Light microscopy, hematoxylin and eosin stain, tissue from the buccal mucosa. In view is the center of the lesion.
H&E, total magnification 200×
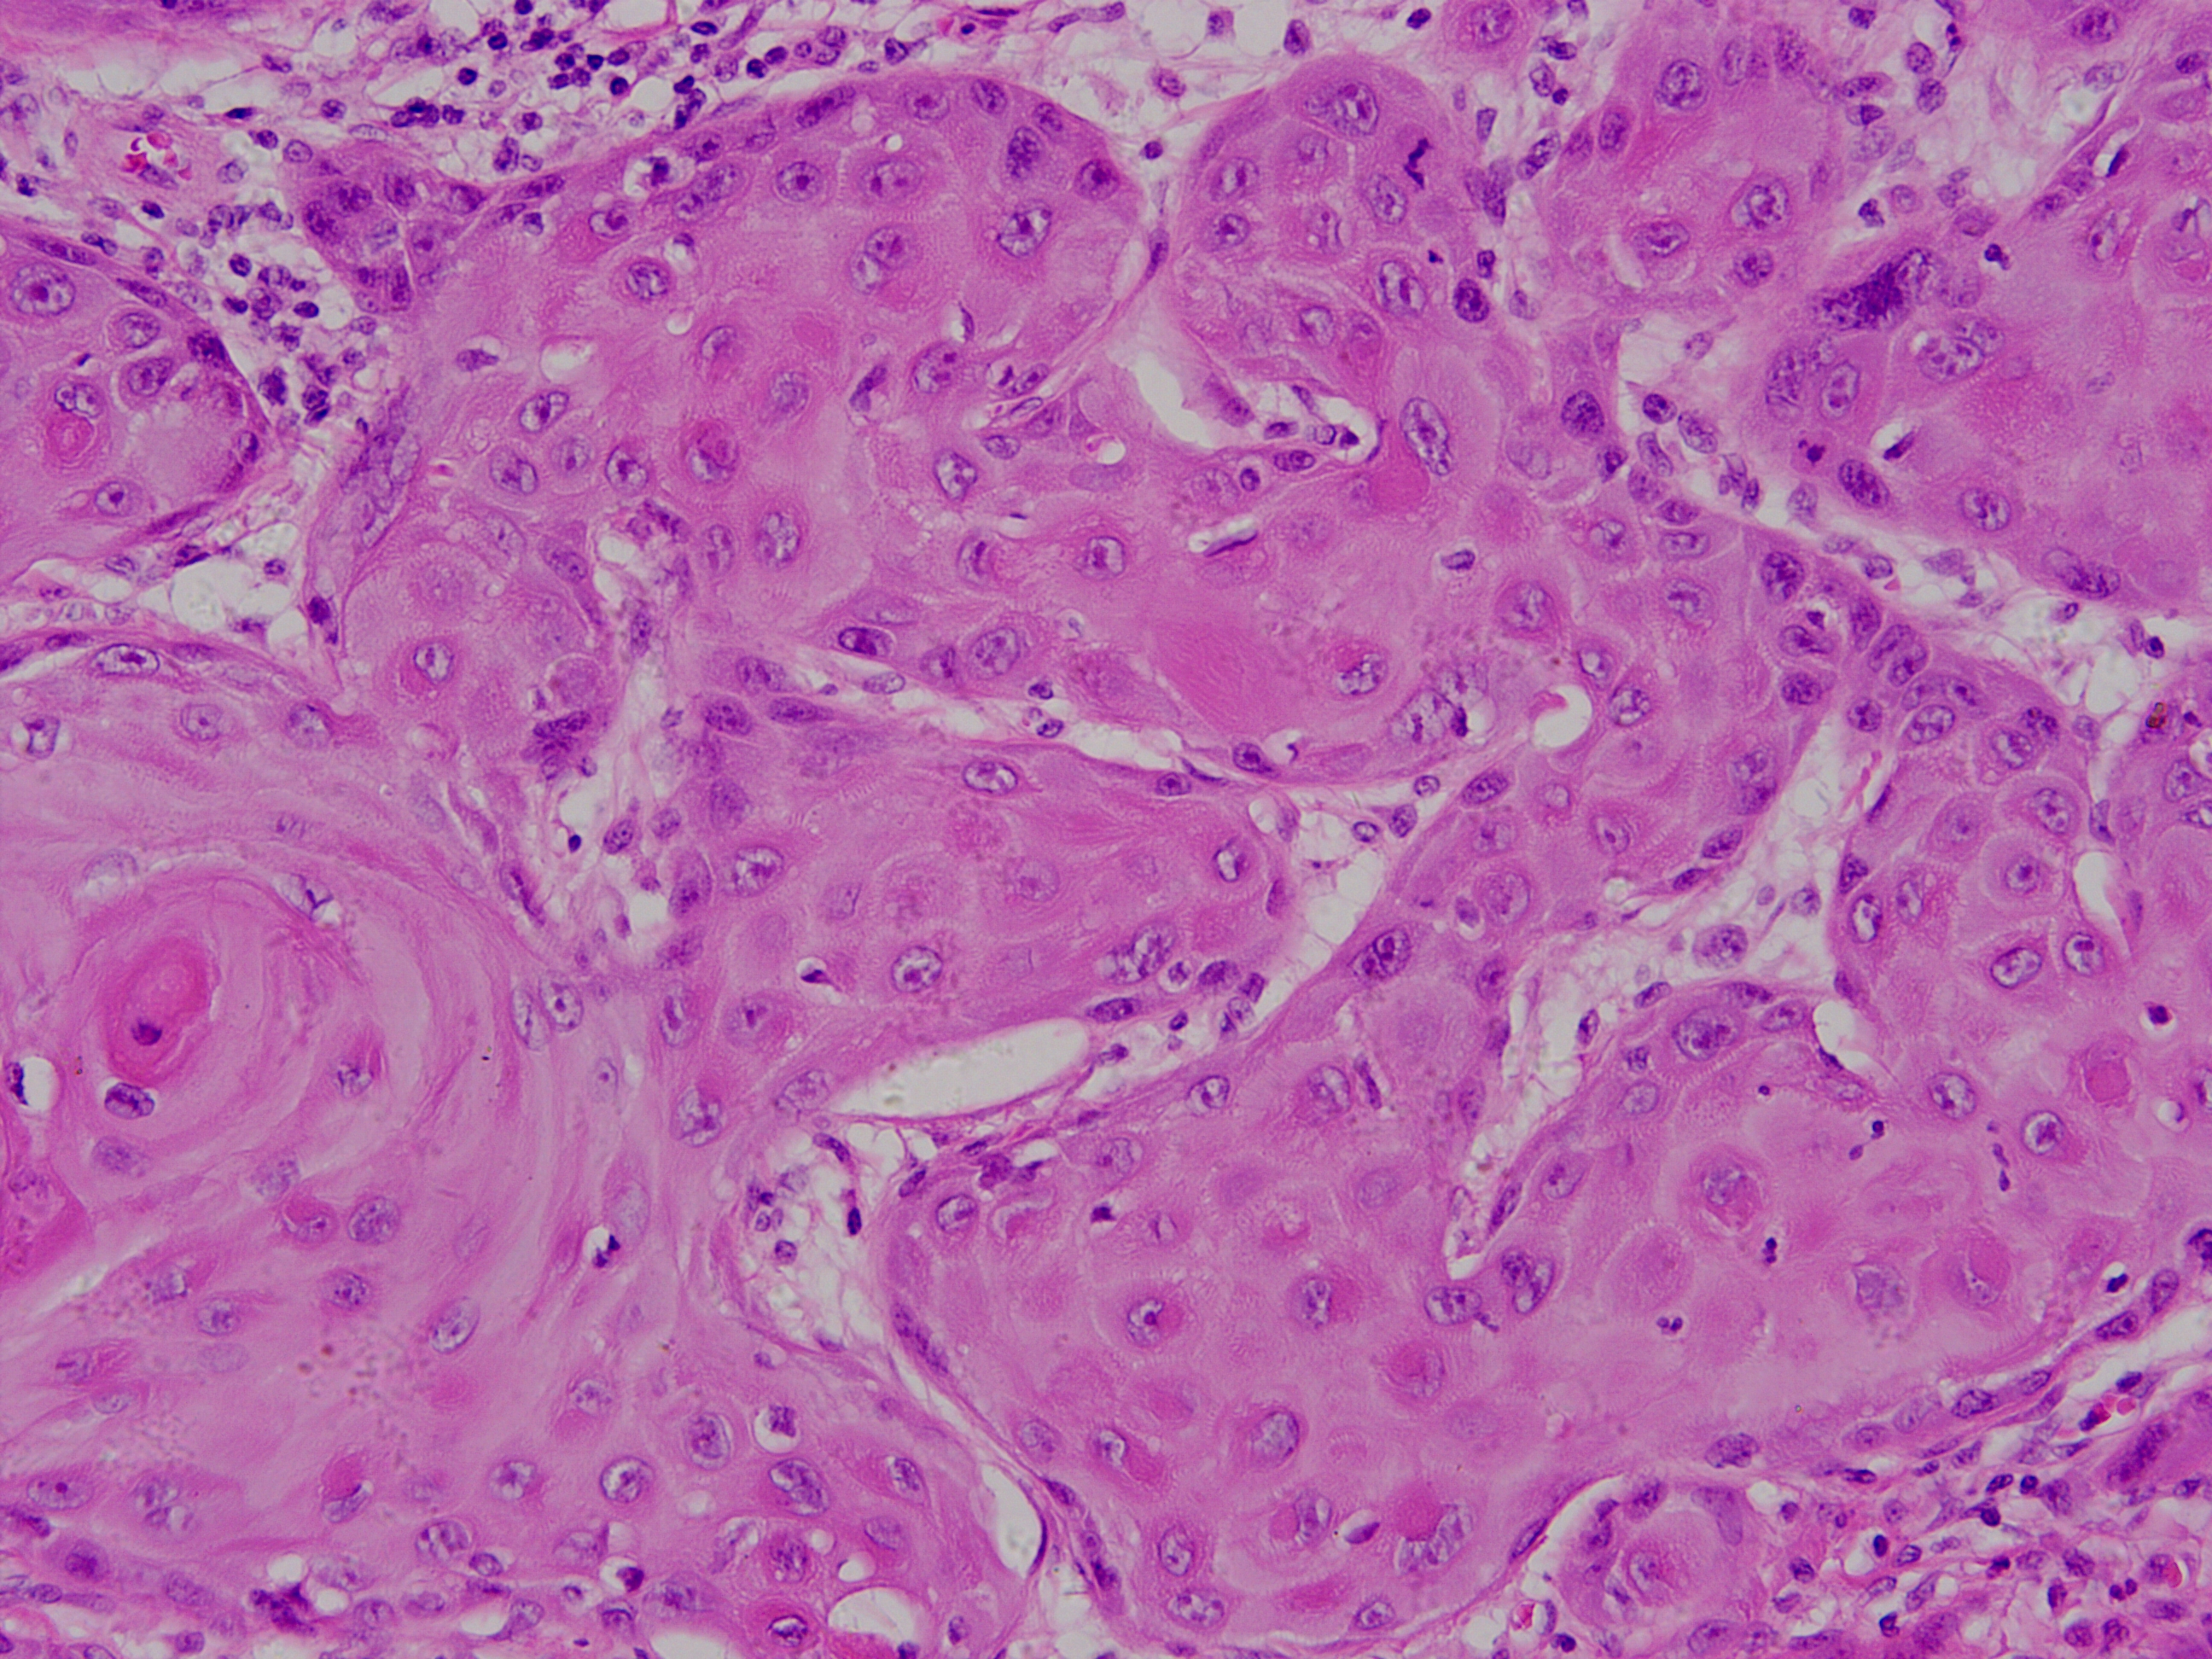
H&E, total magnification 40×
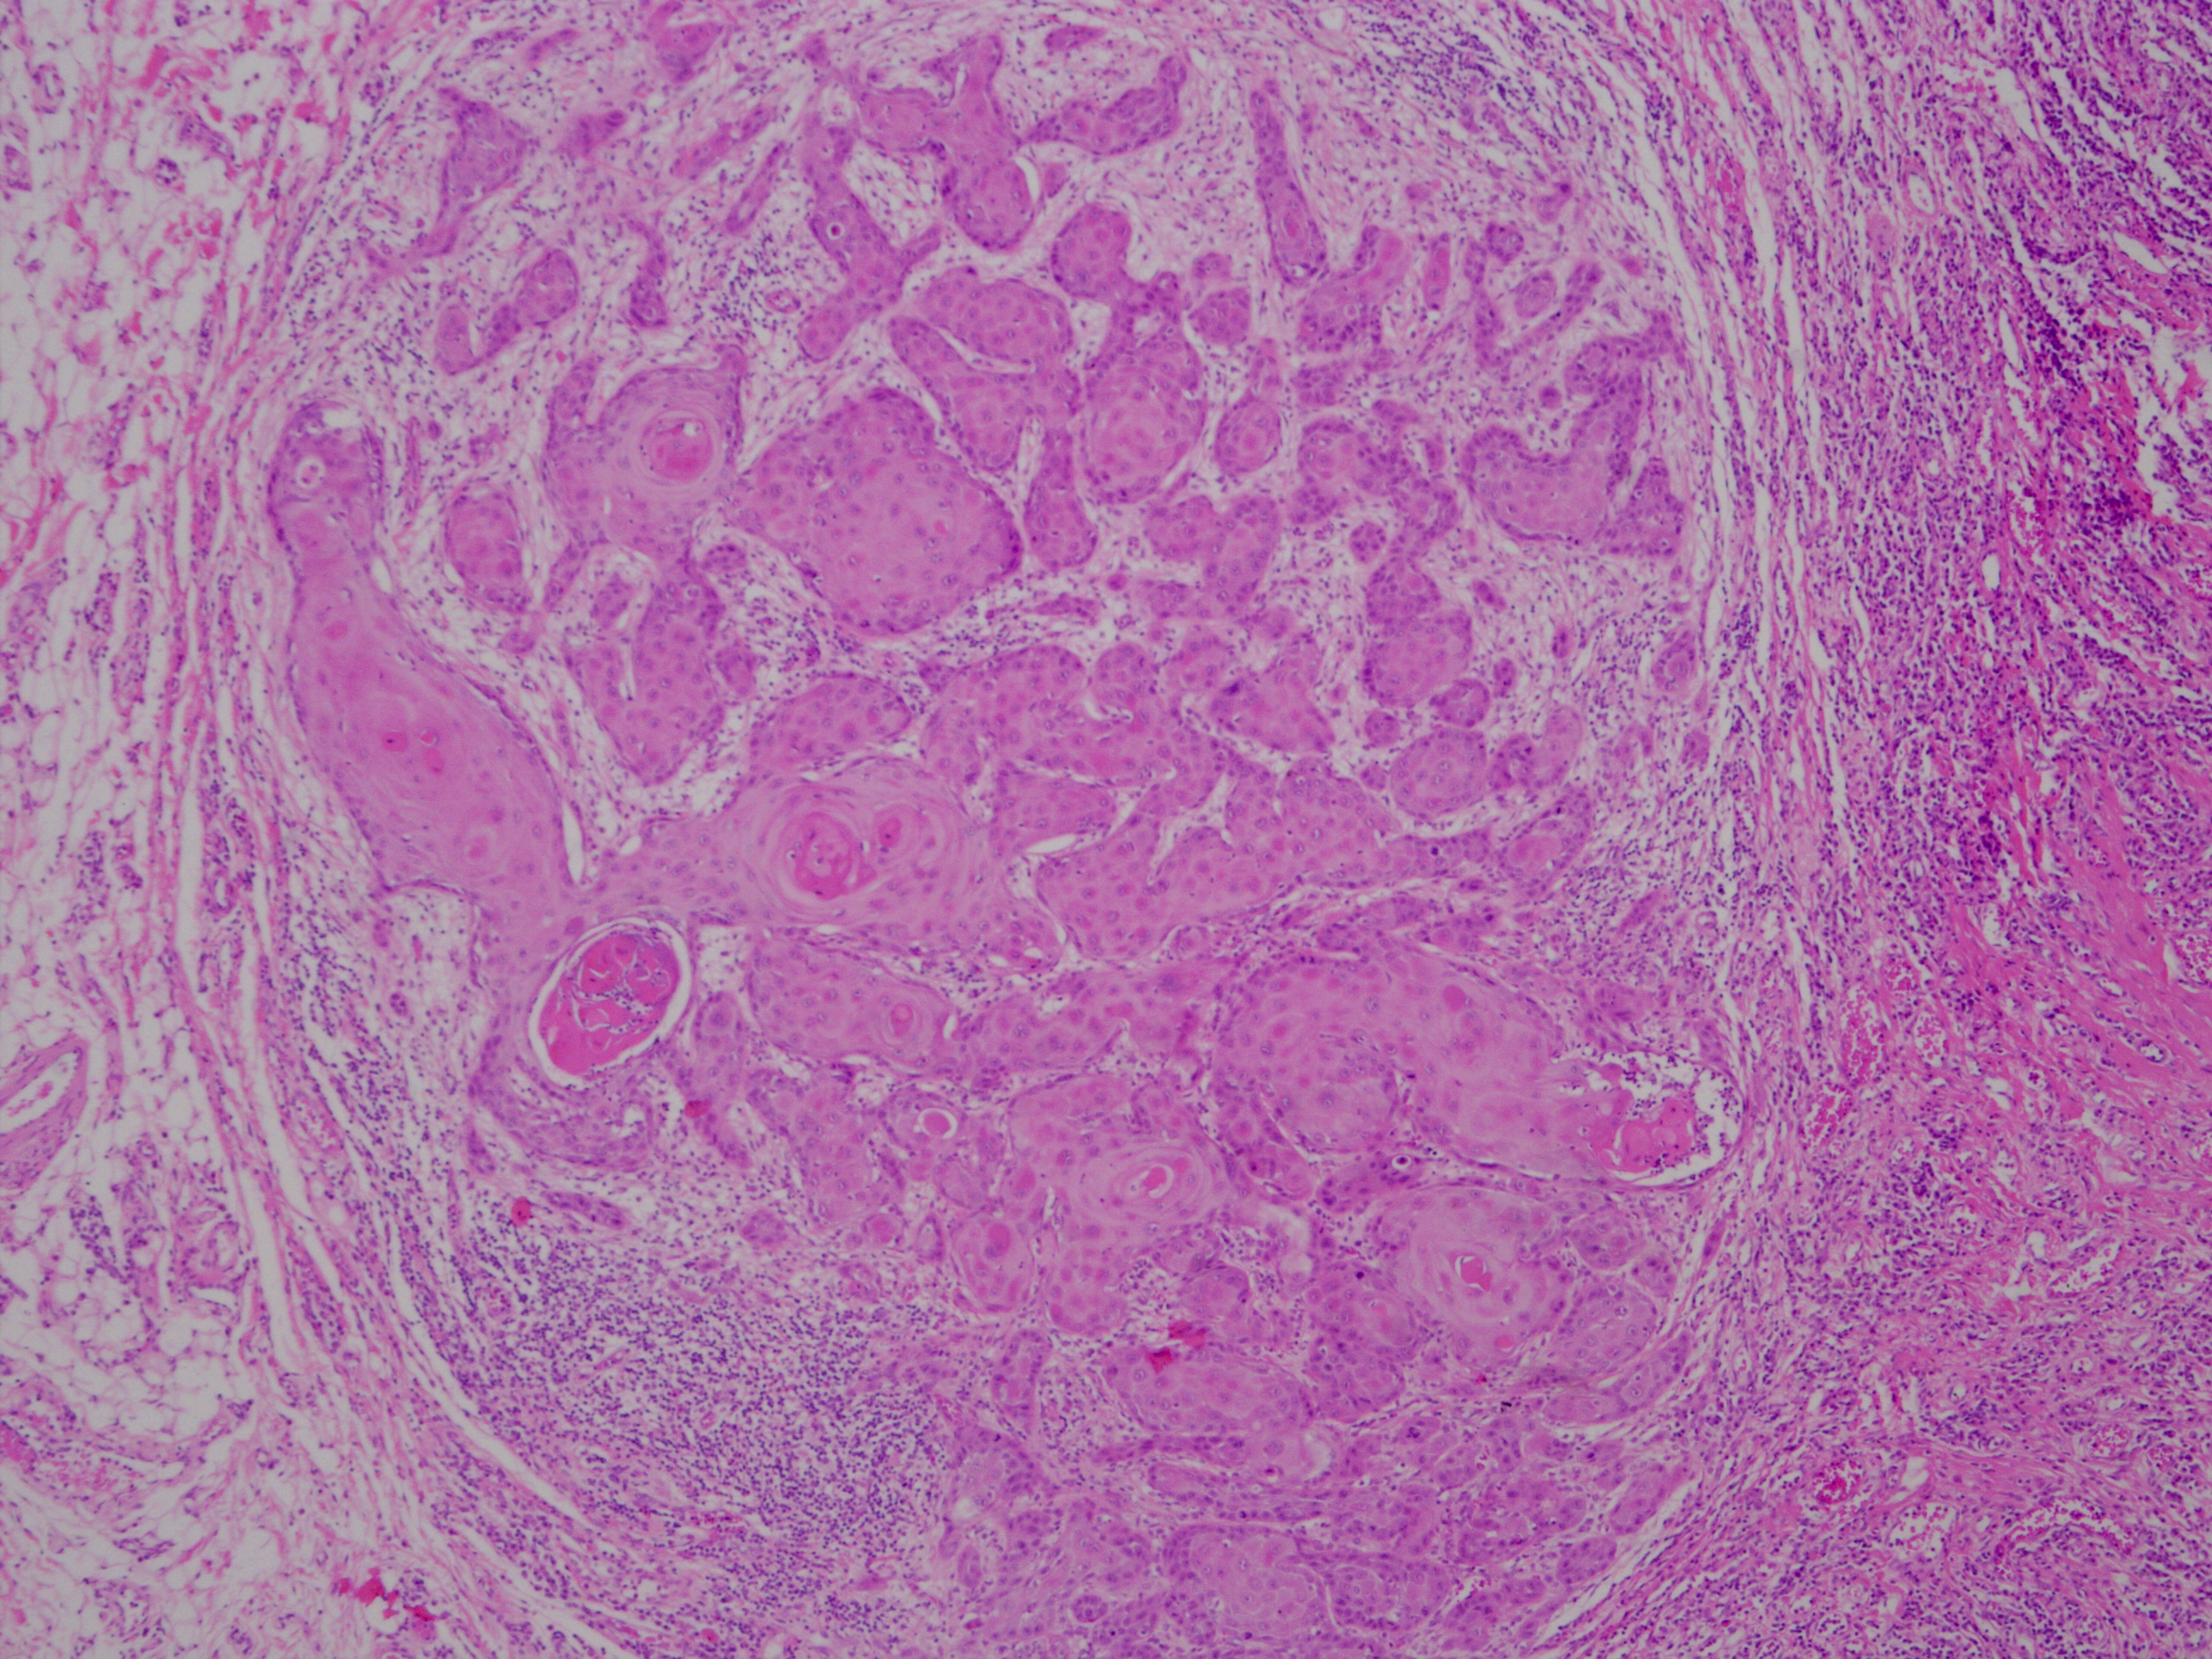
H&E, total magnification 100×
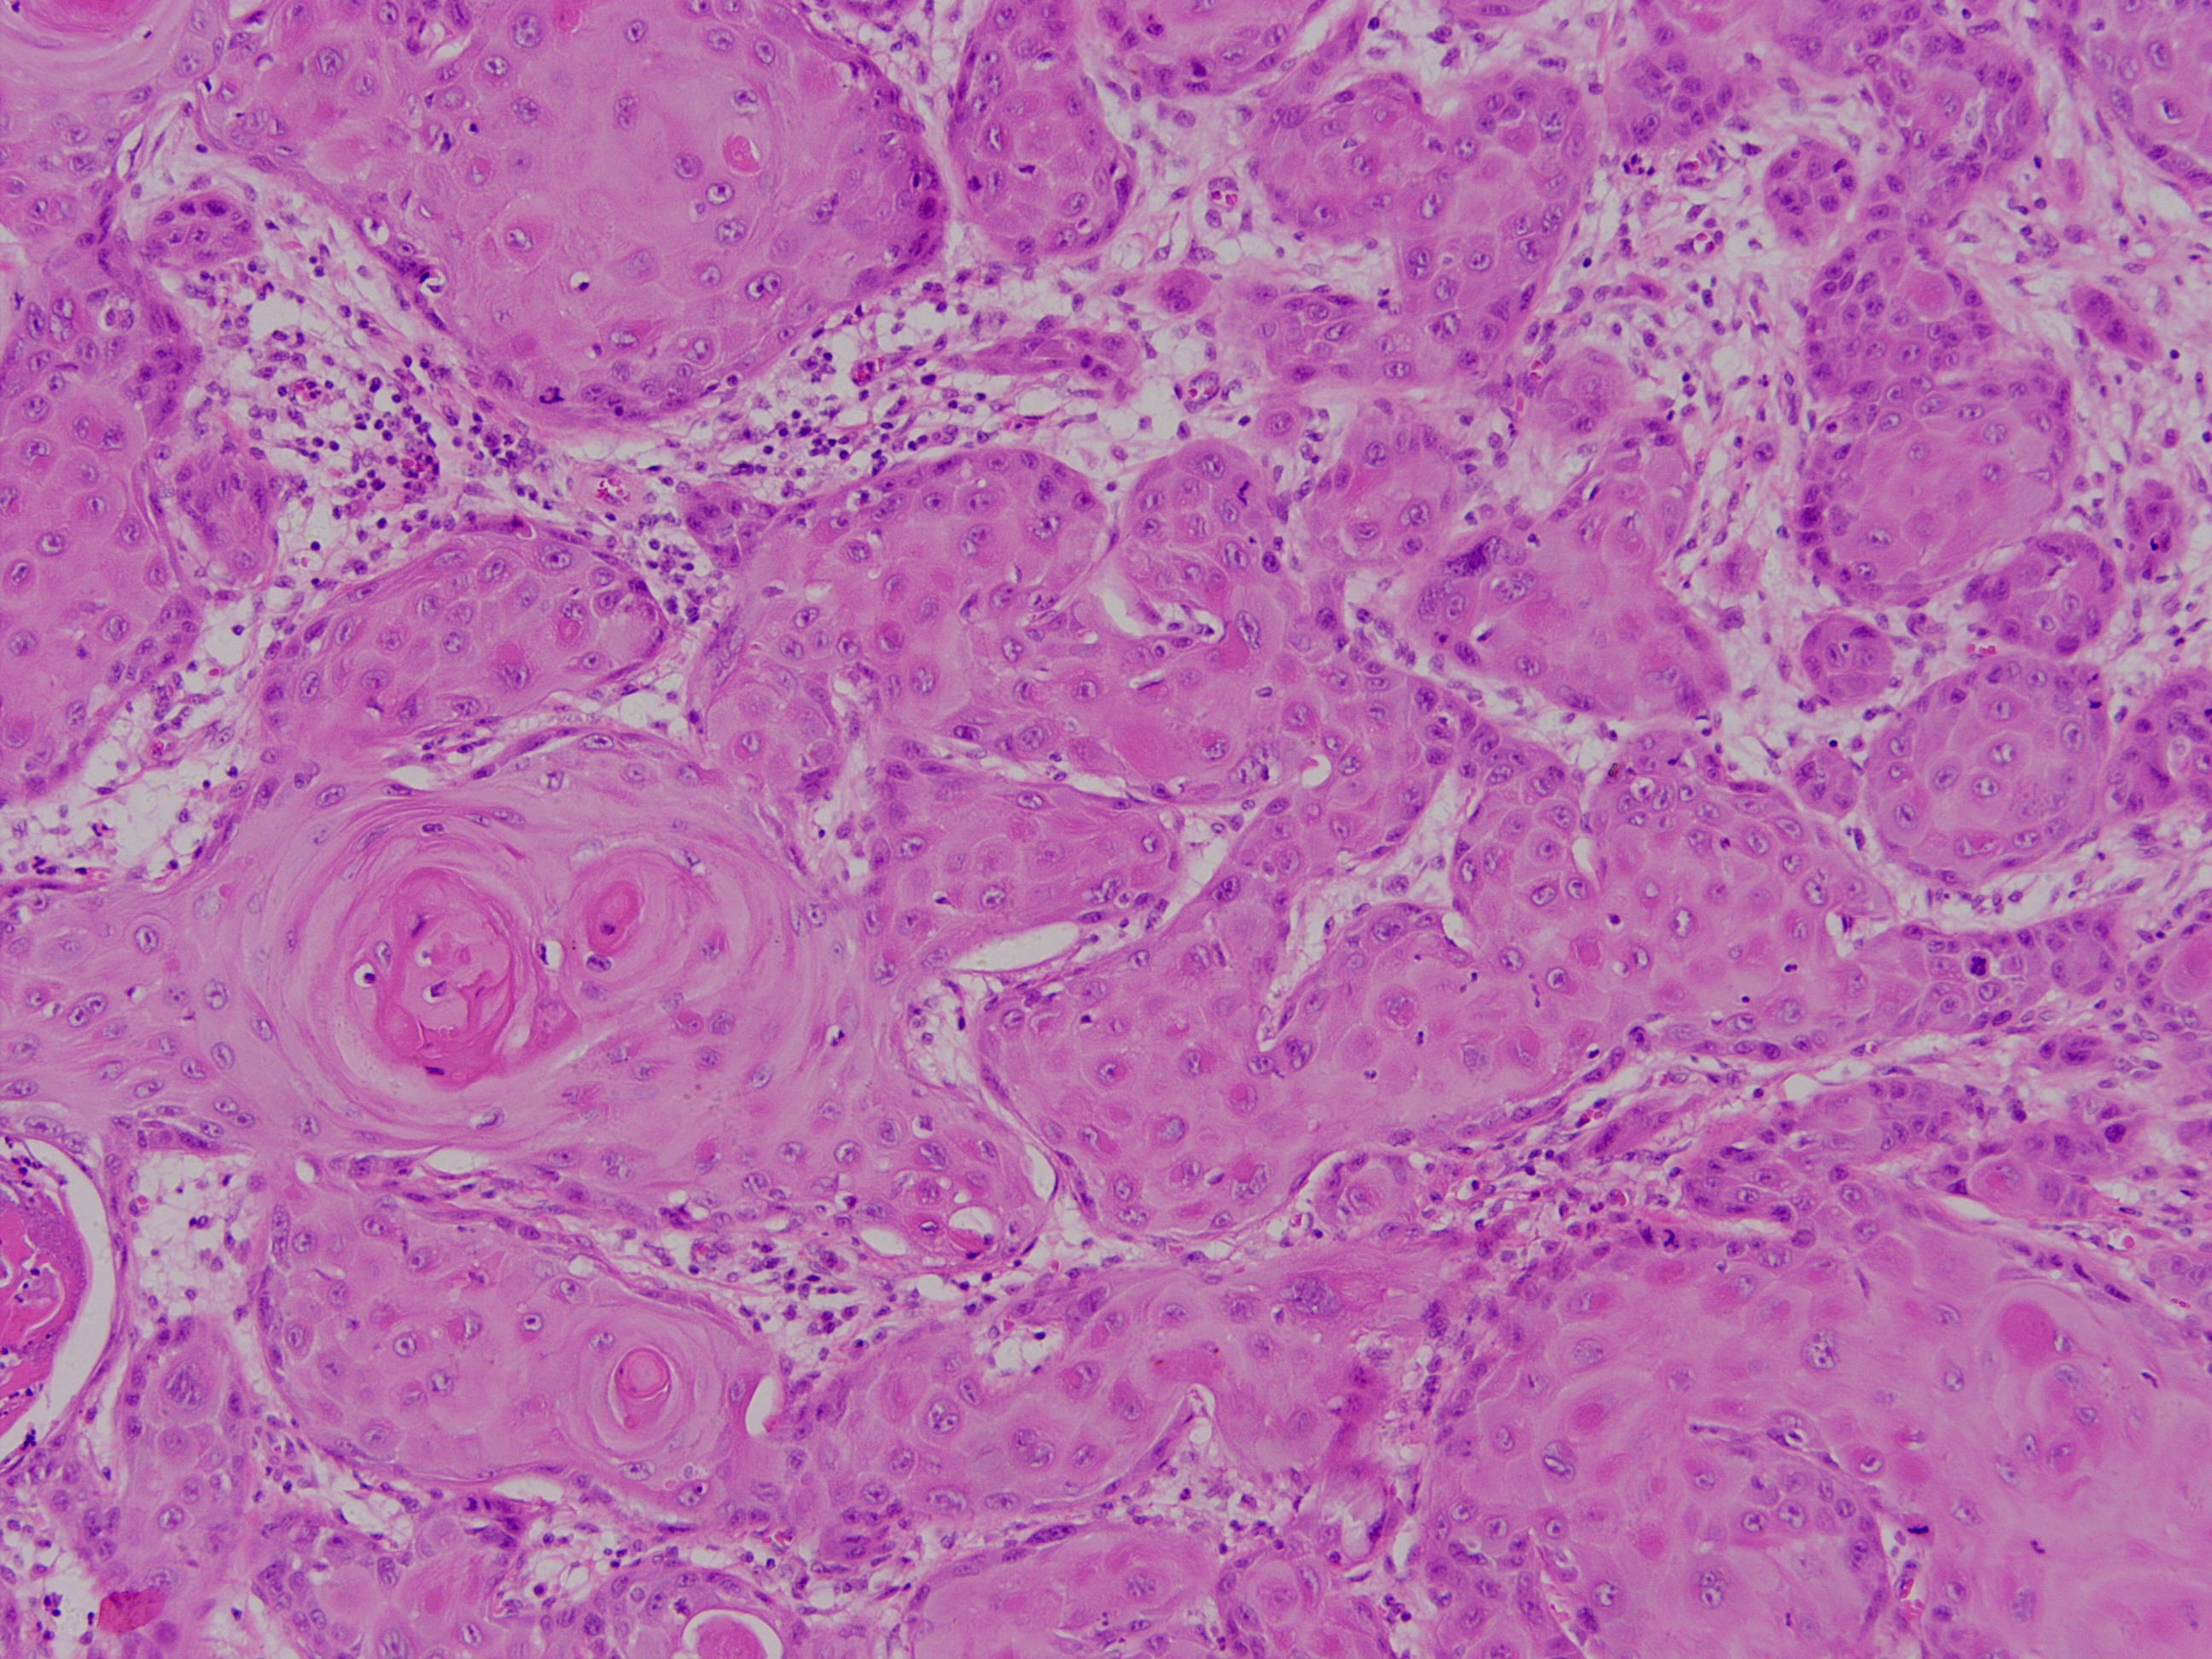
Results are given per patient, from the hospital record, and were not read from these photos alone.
The patient's tumor was reported as well differentiated oral squamous cell carcinoma. The record also documents metastasis to head and neck lymph nodes. The record does not list perineural invasion (PNI) or vascular invasion. The resection margin was recorded as negative.